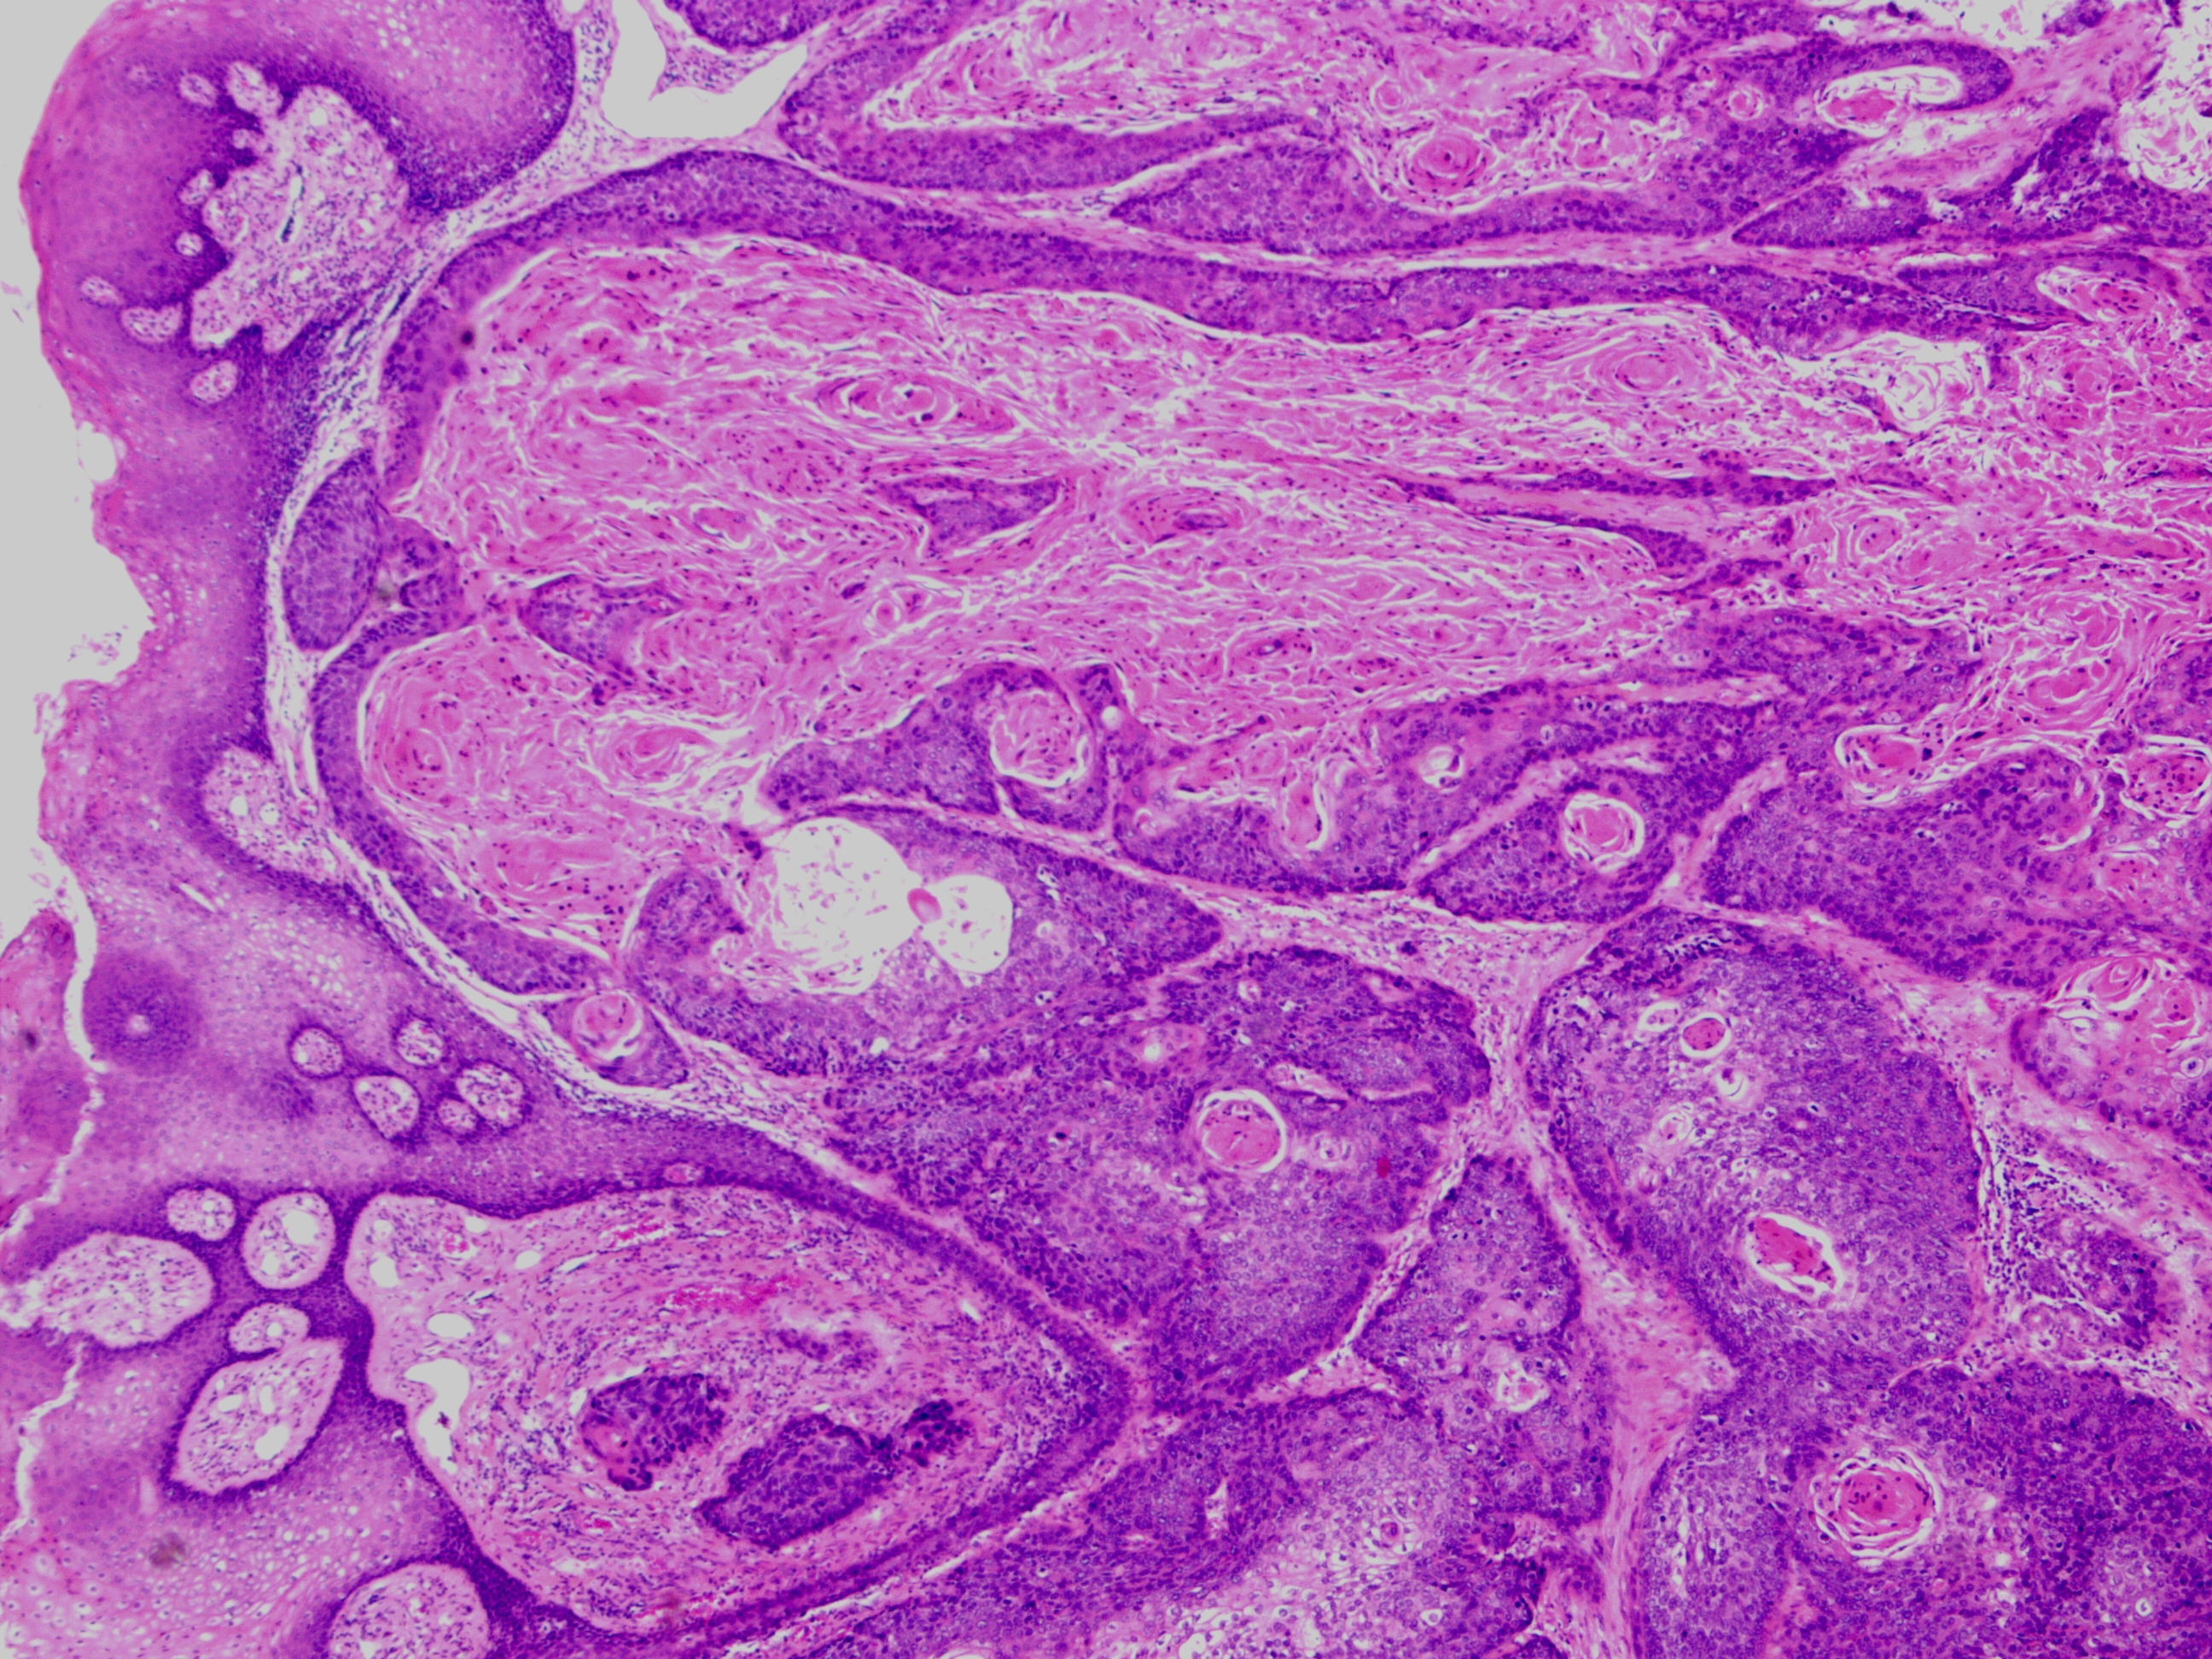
Above: 4× objective.
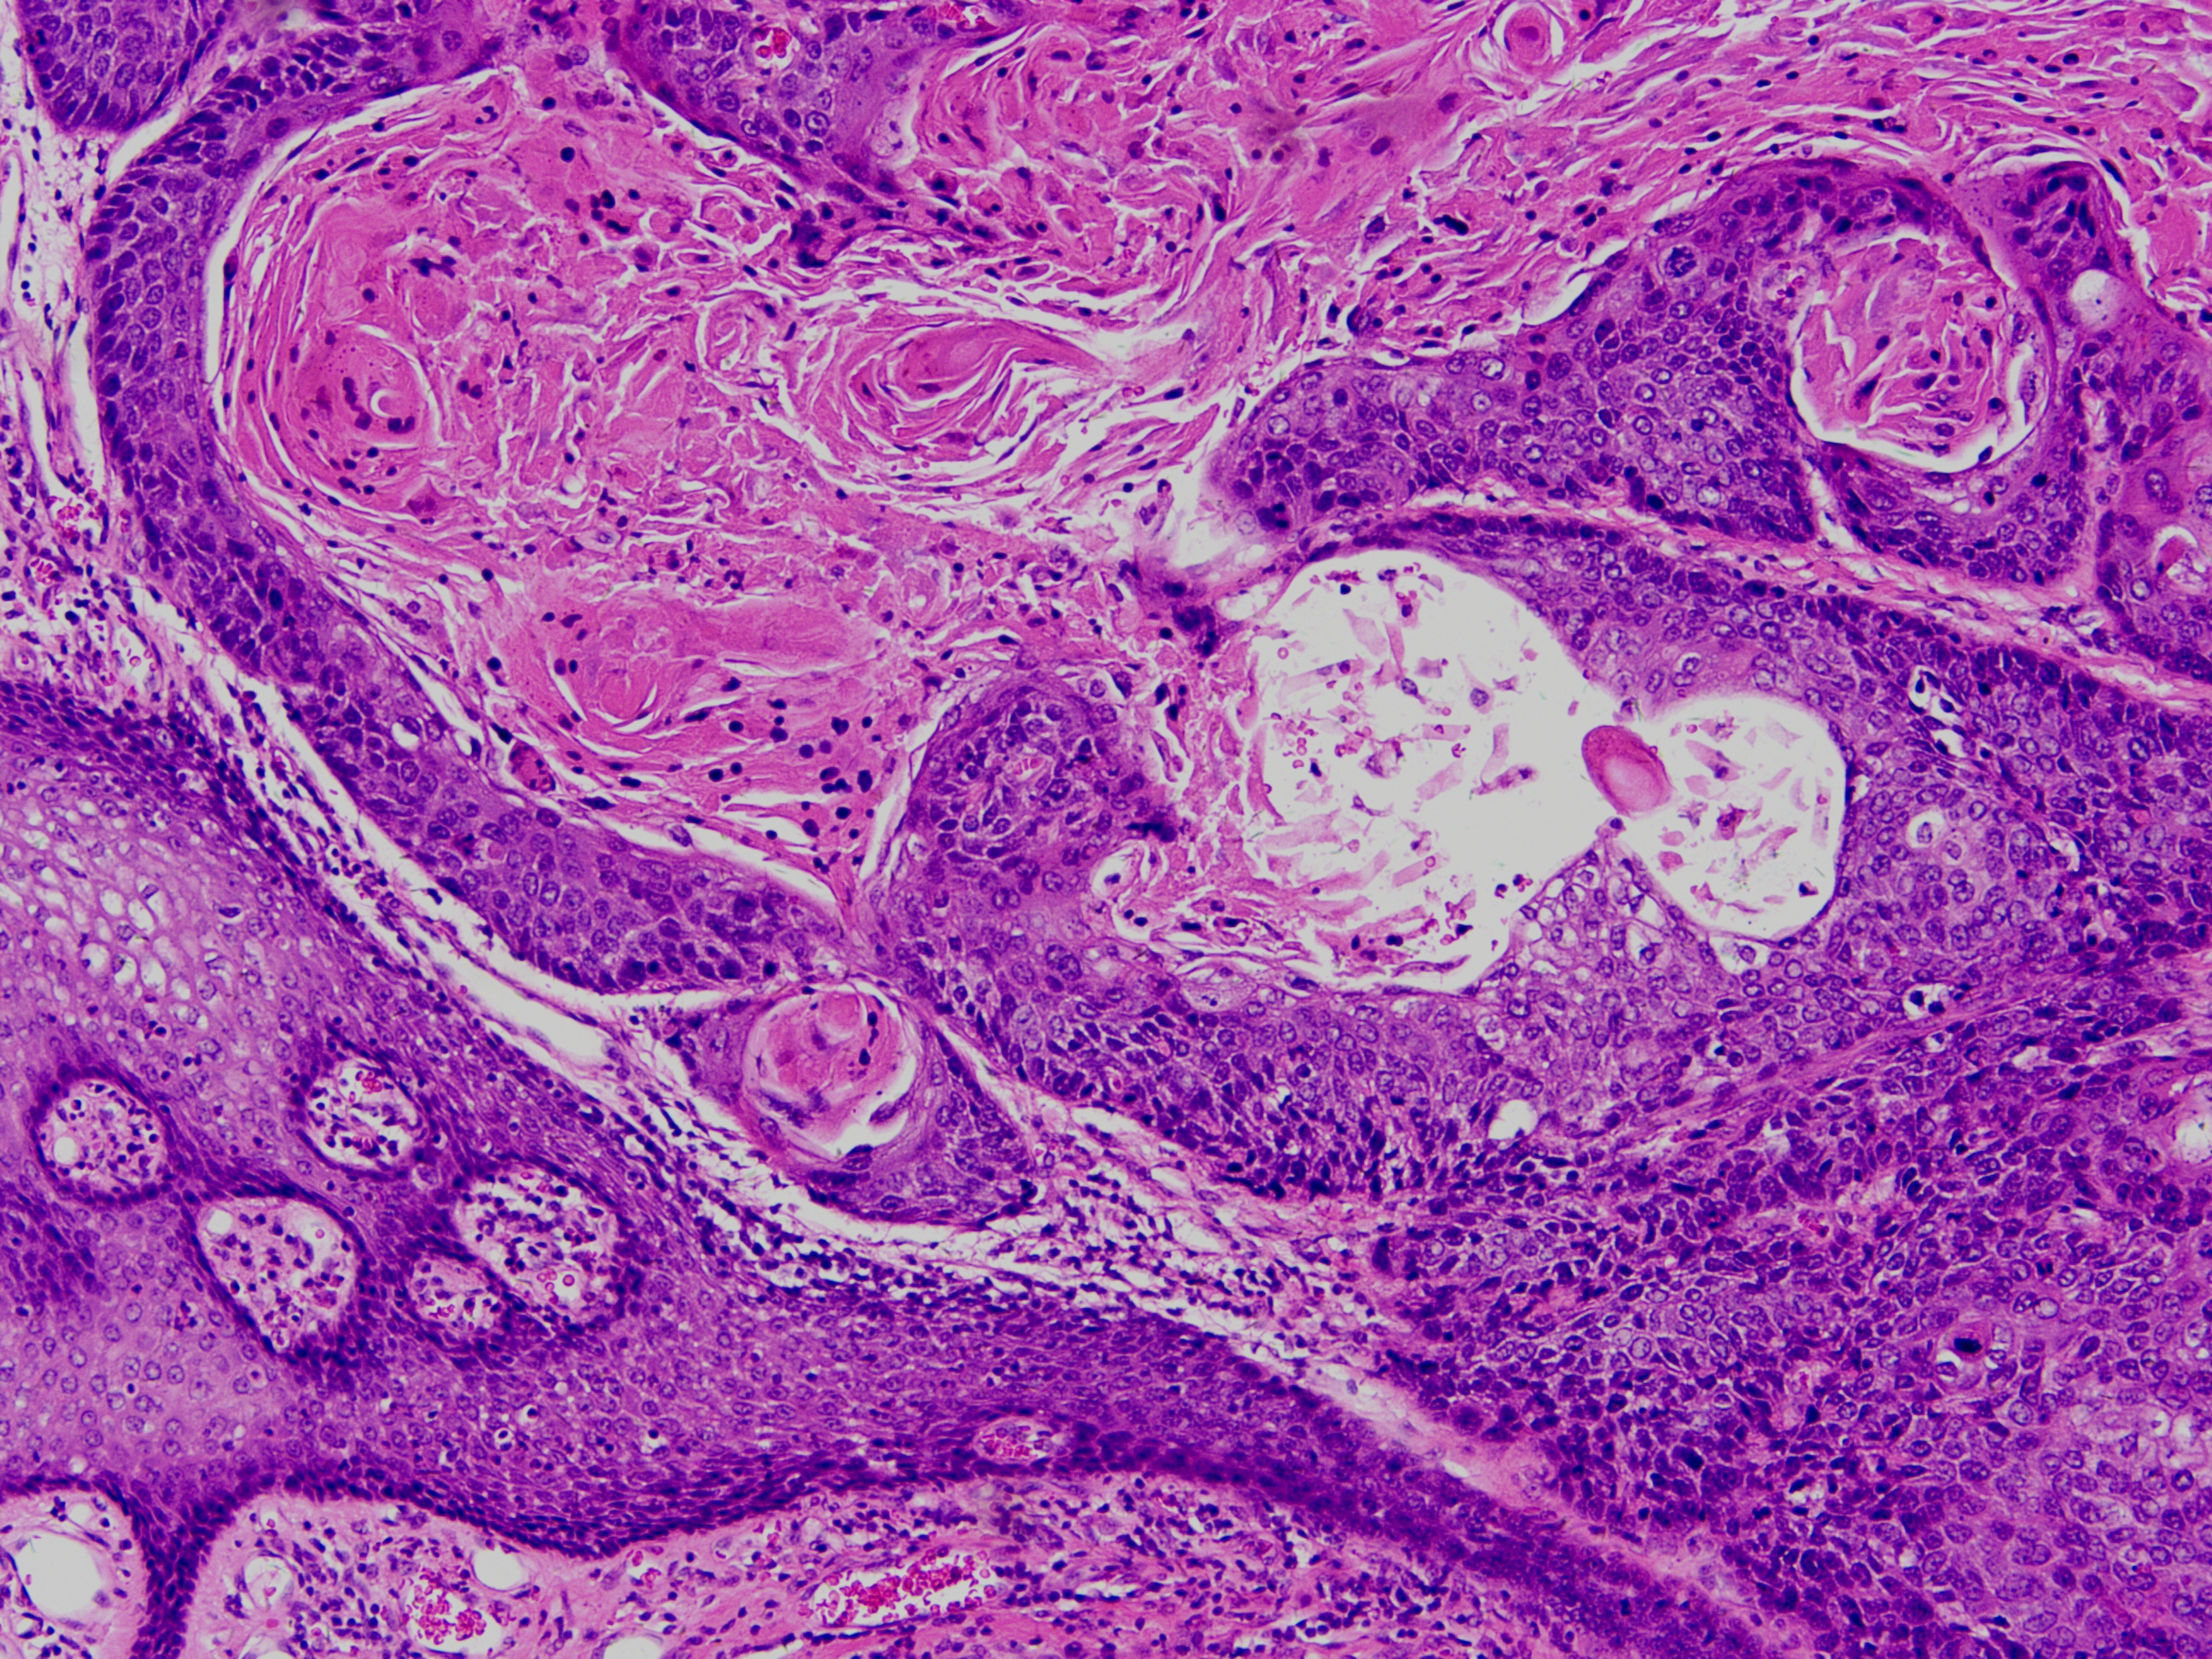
Above: 10× objective.
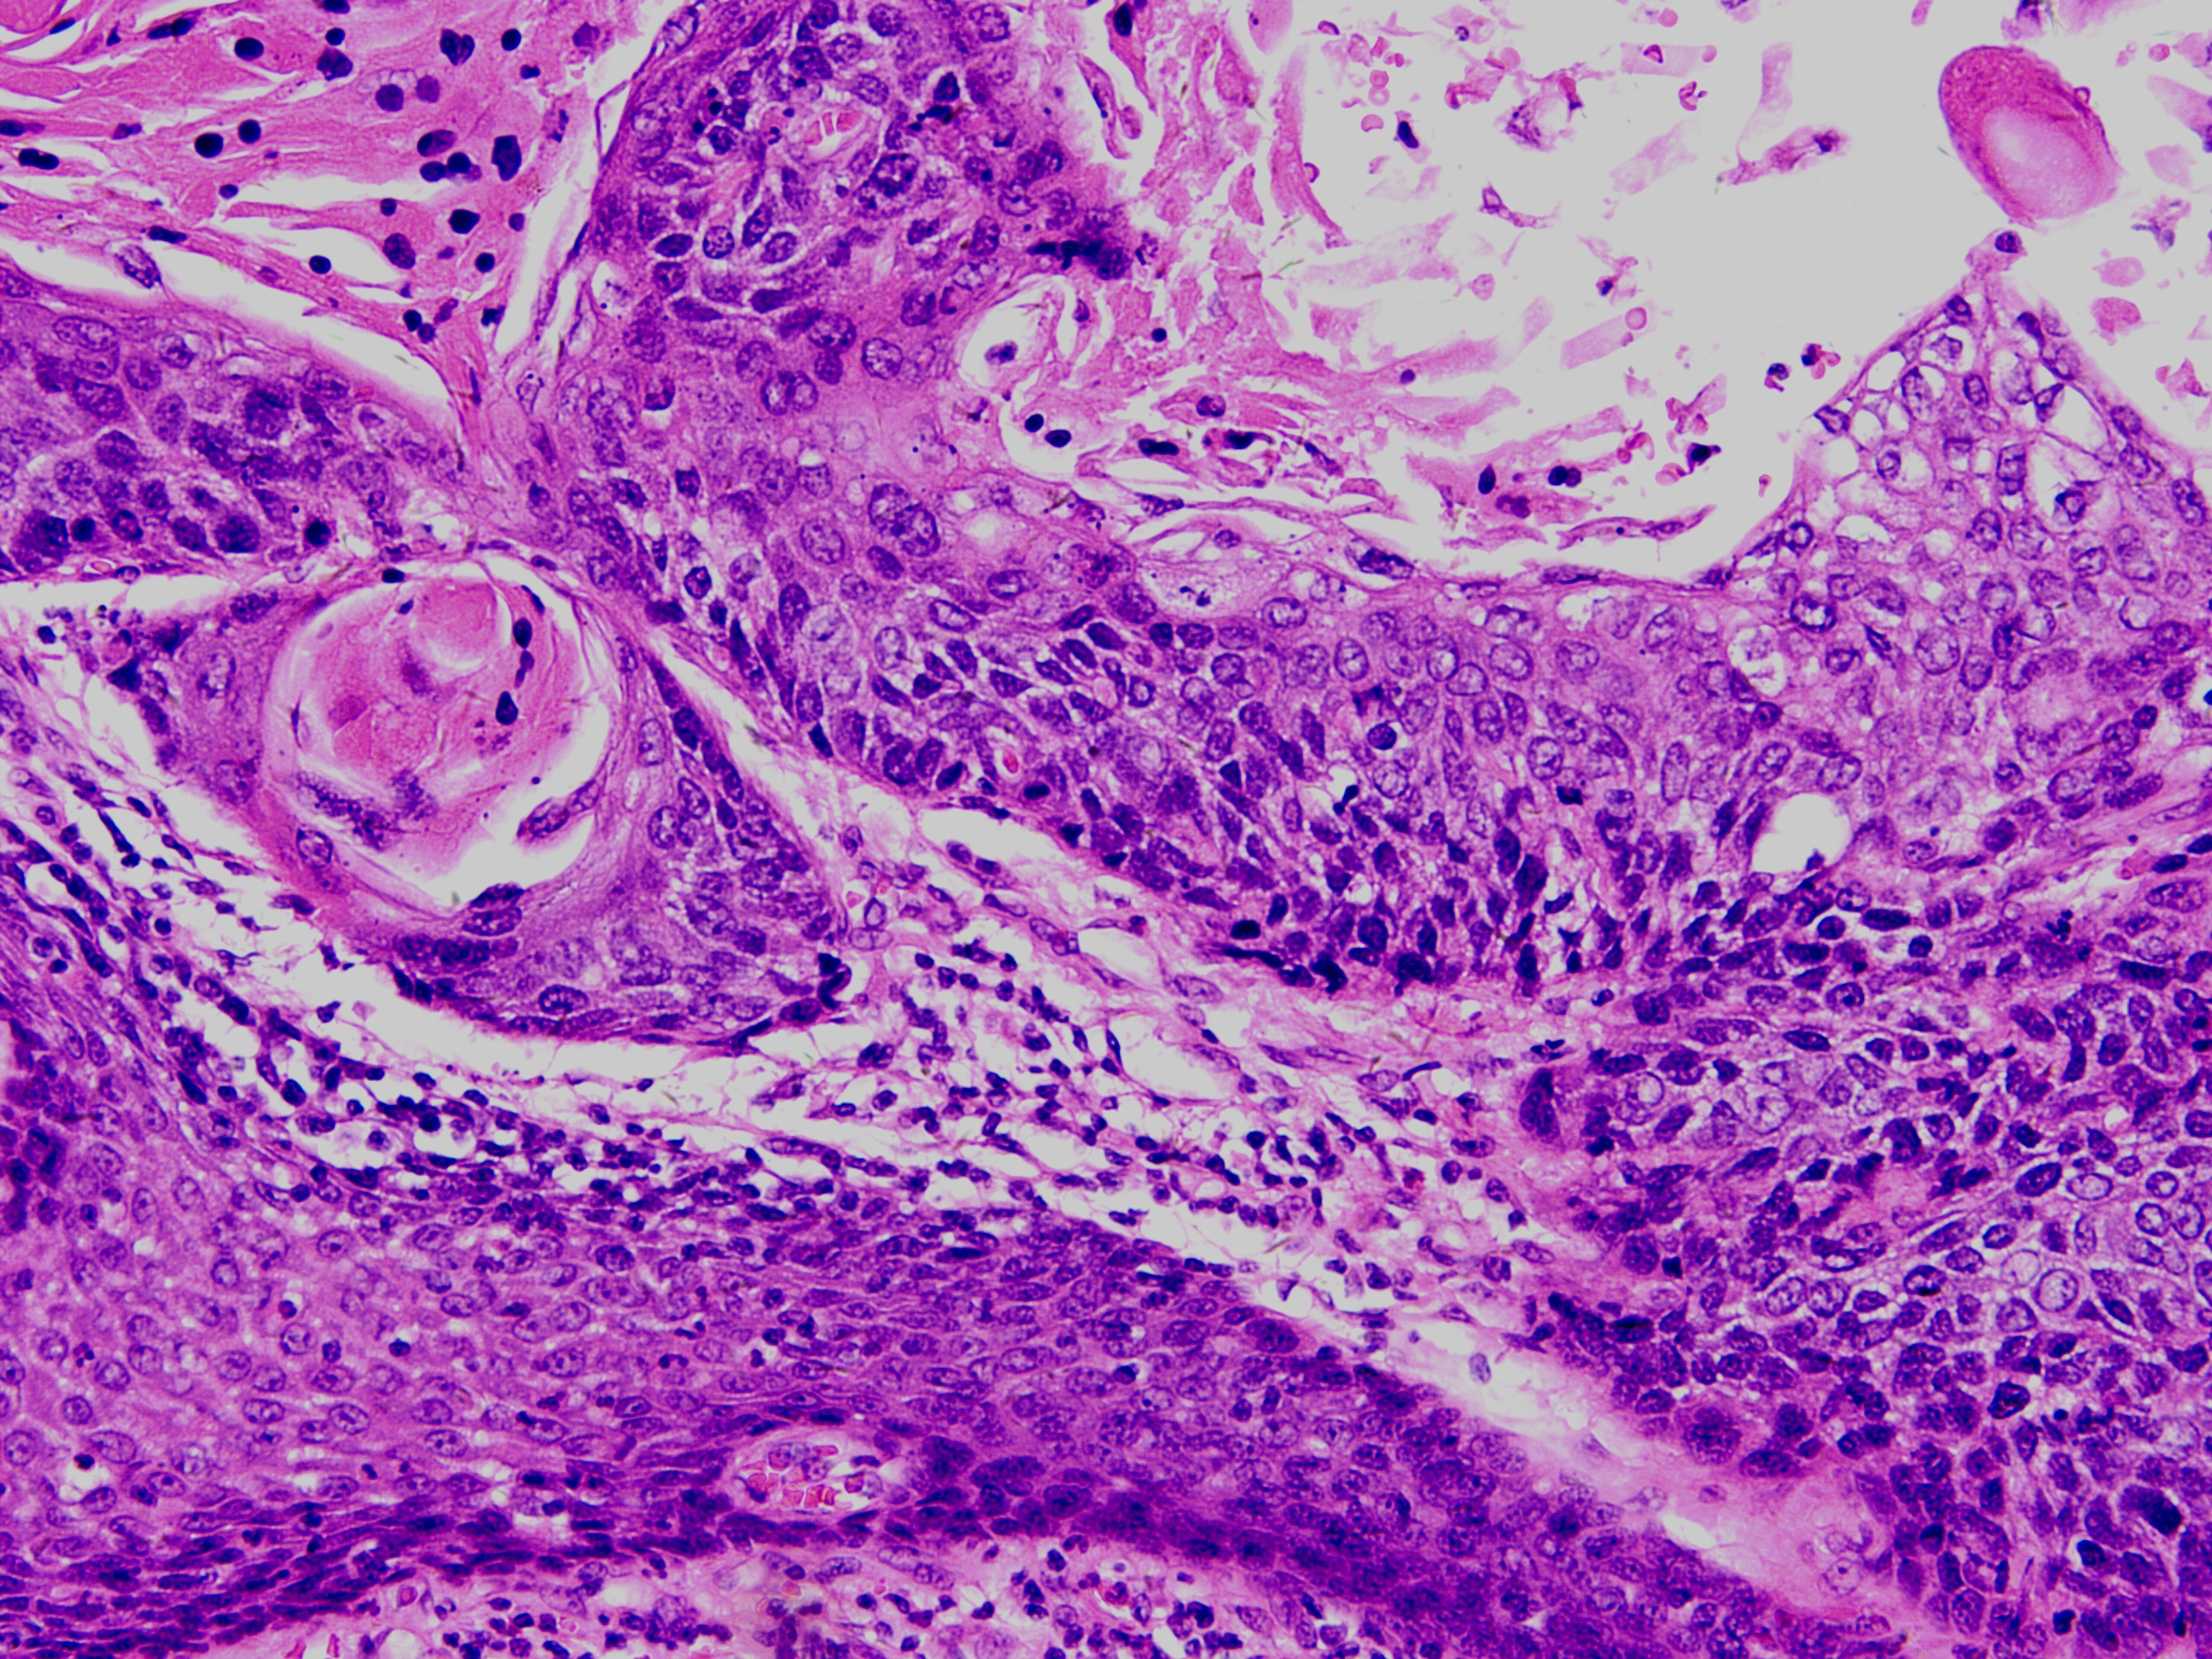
Above: 20× objective.
Histology of a lesion of the tongue (H&E). The pathologist photographed the tumor.
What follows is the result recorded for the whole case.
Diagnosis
Moderately differentiated squamous cell carcinoma (G2).